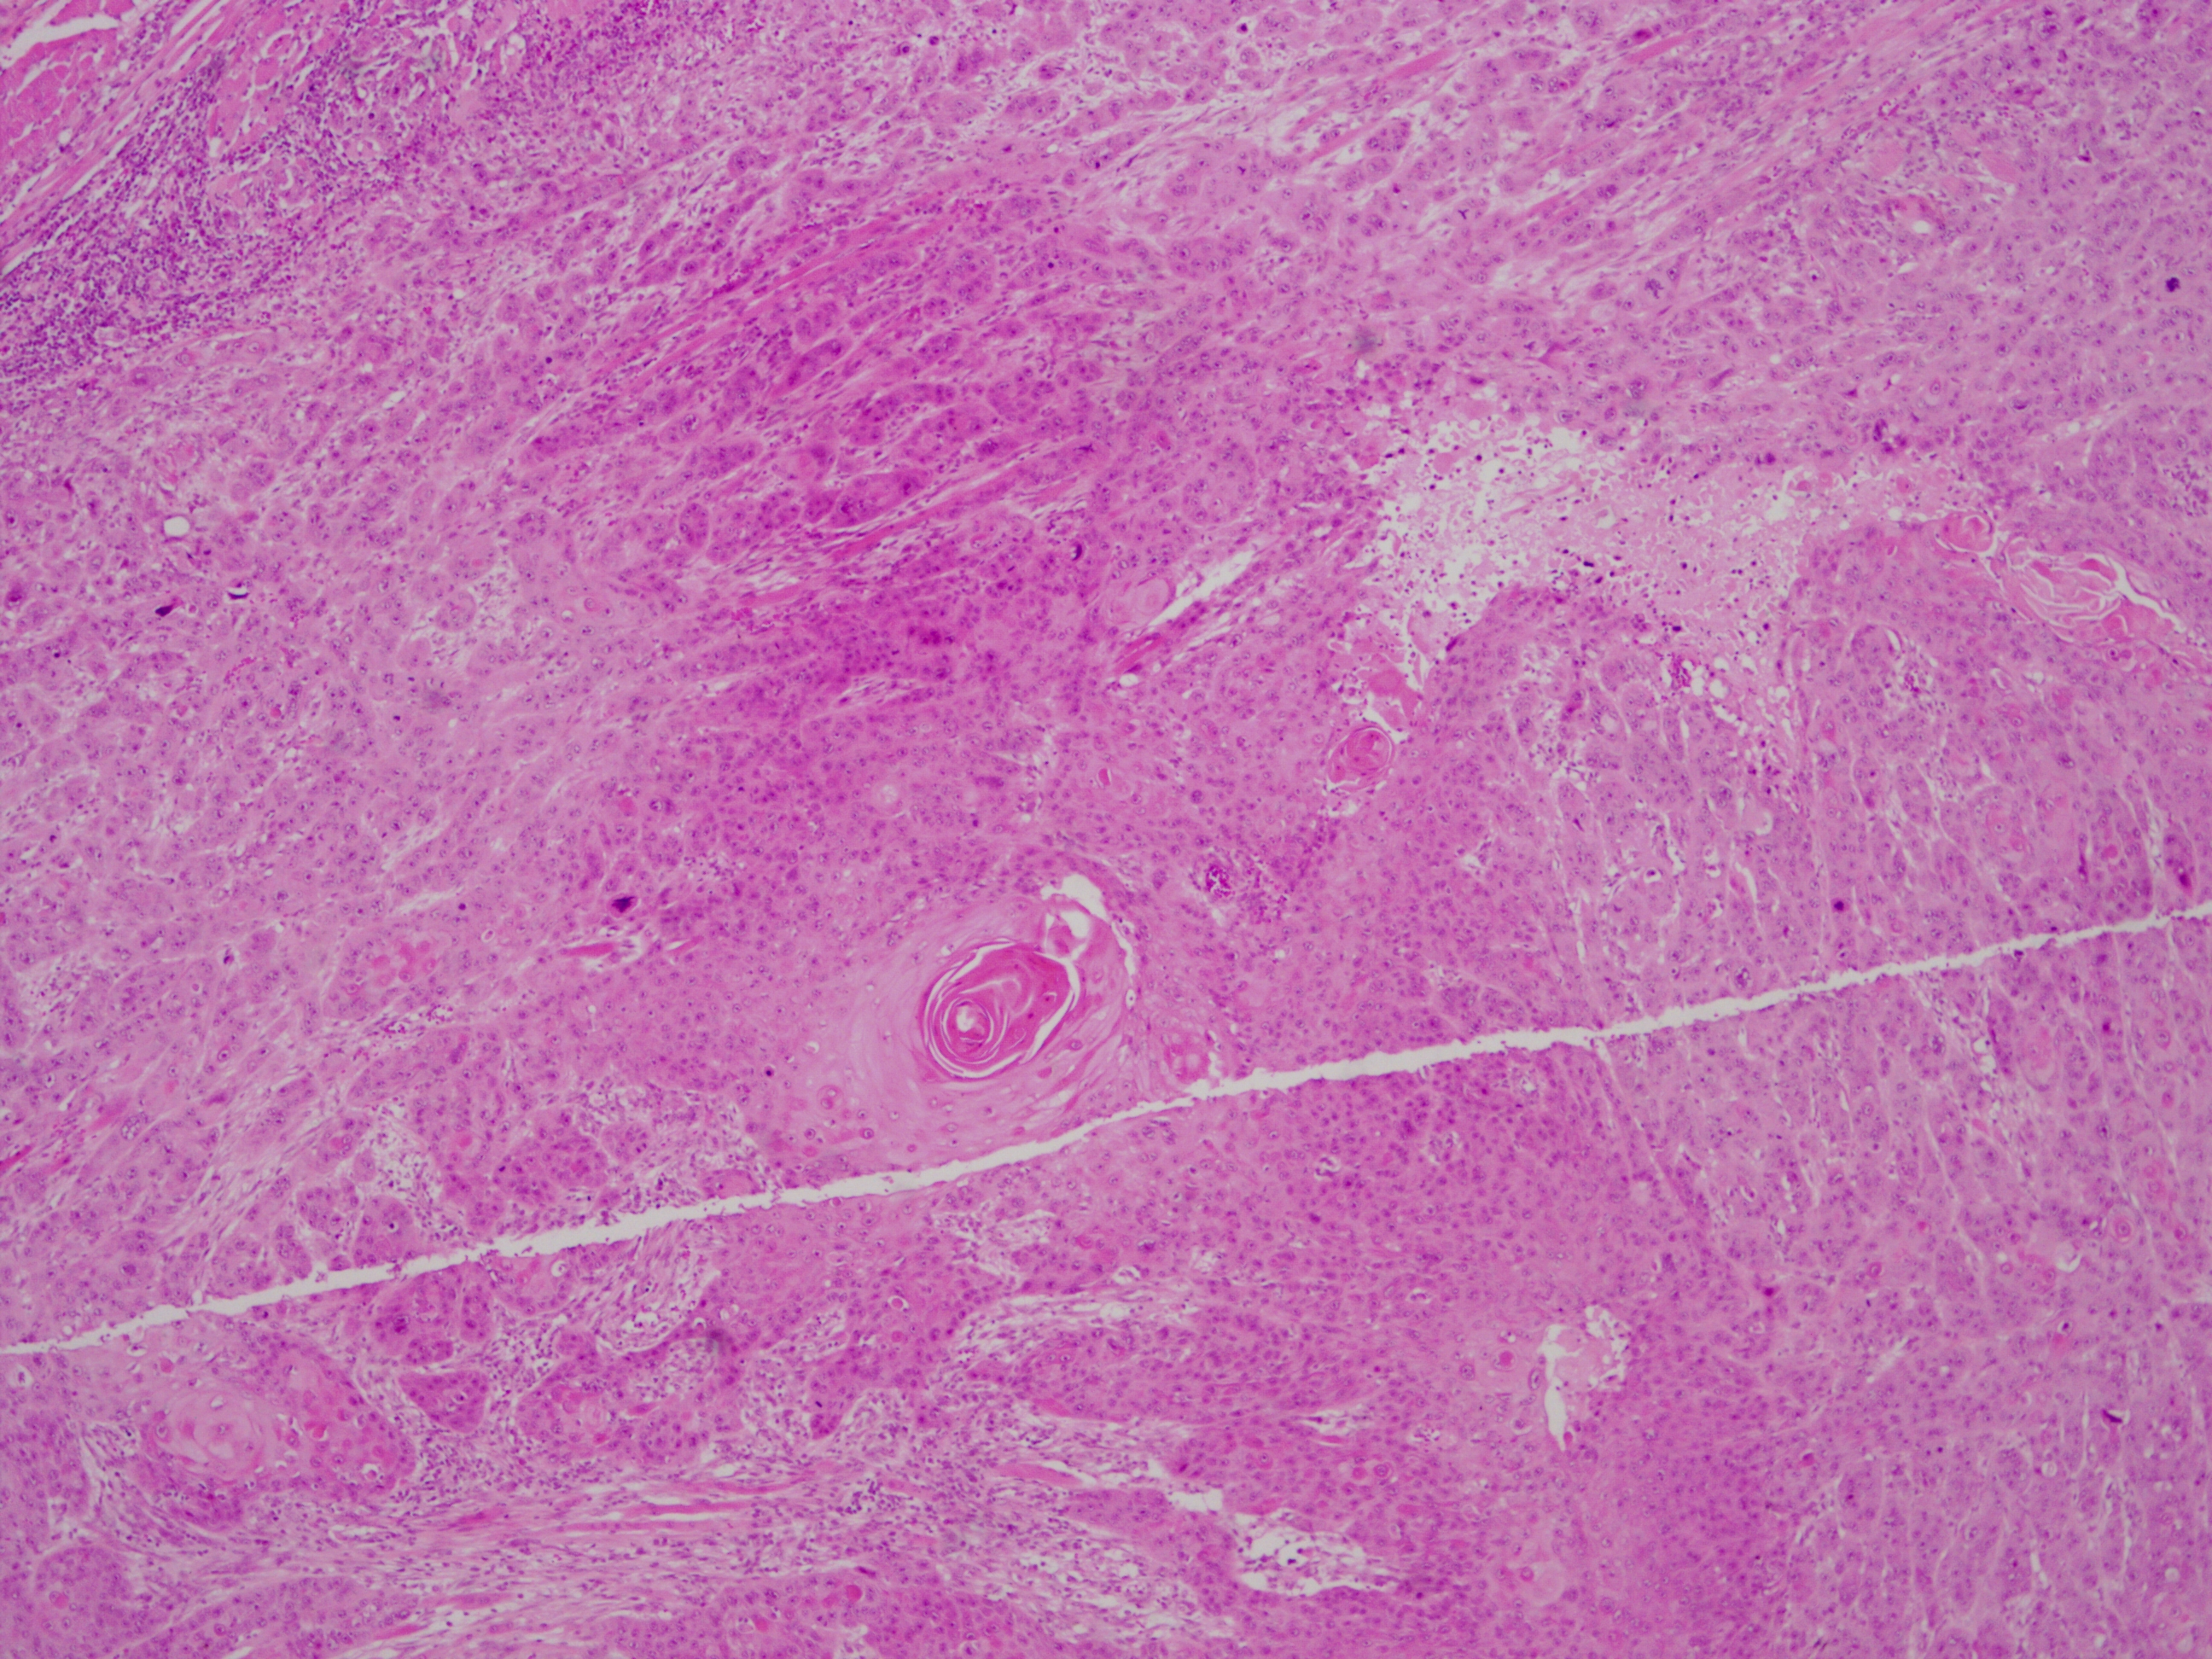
(H&E, total magnification 40×)
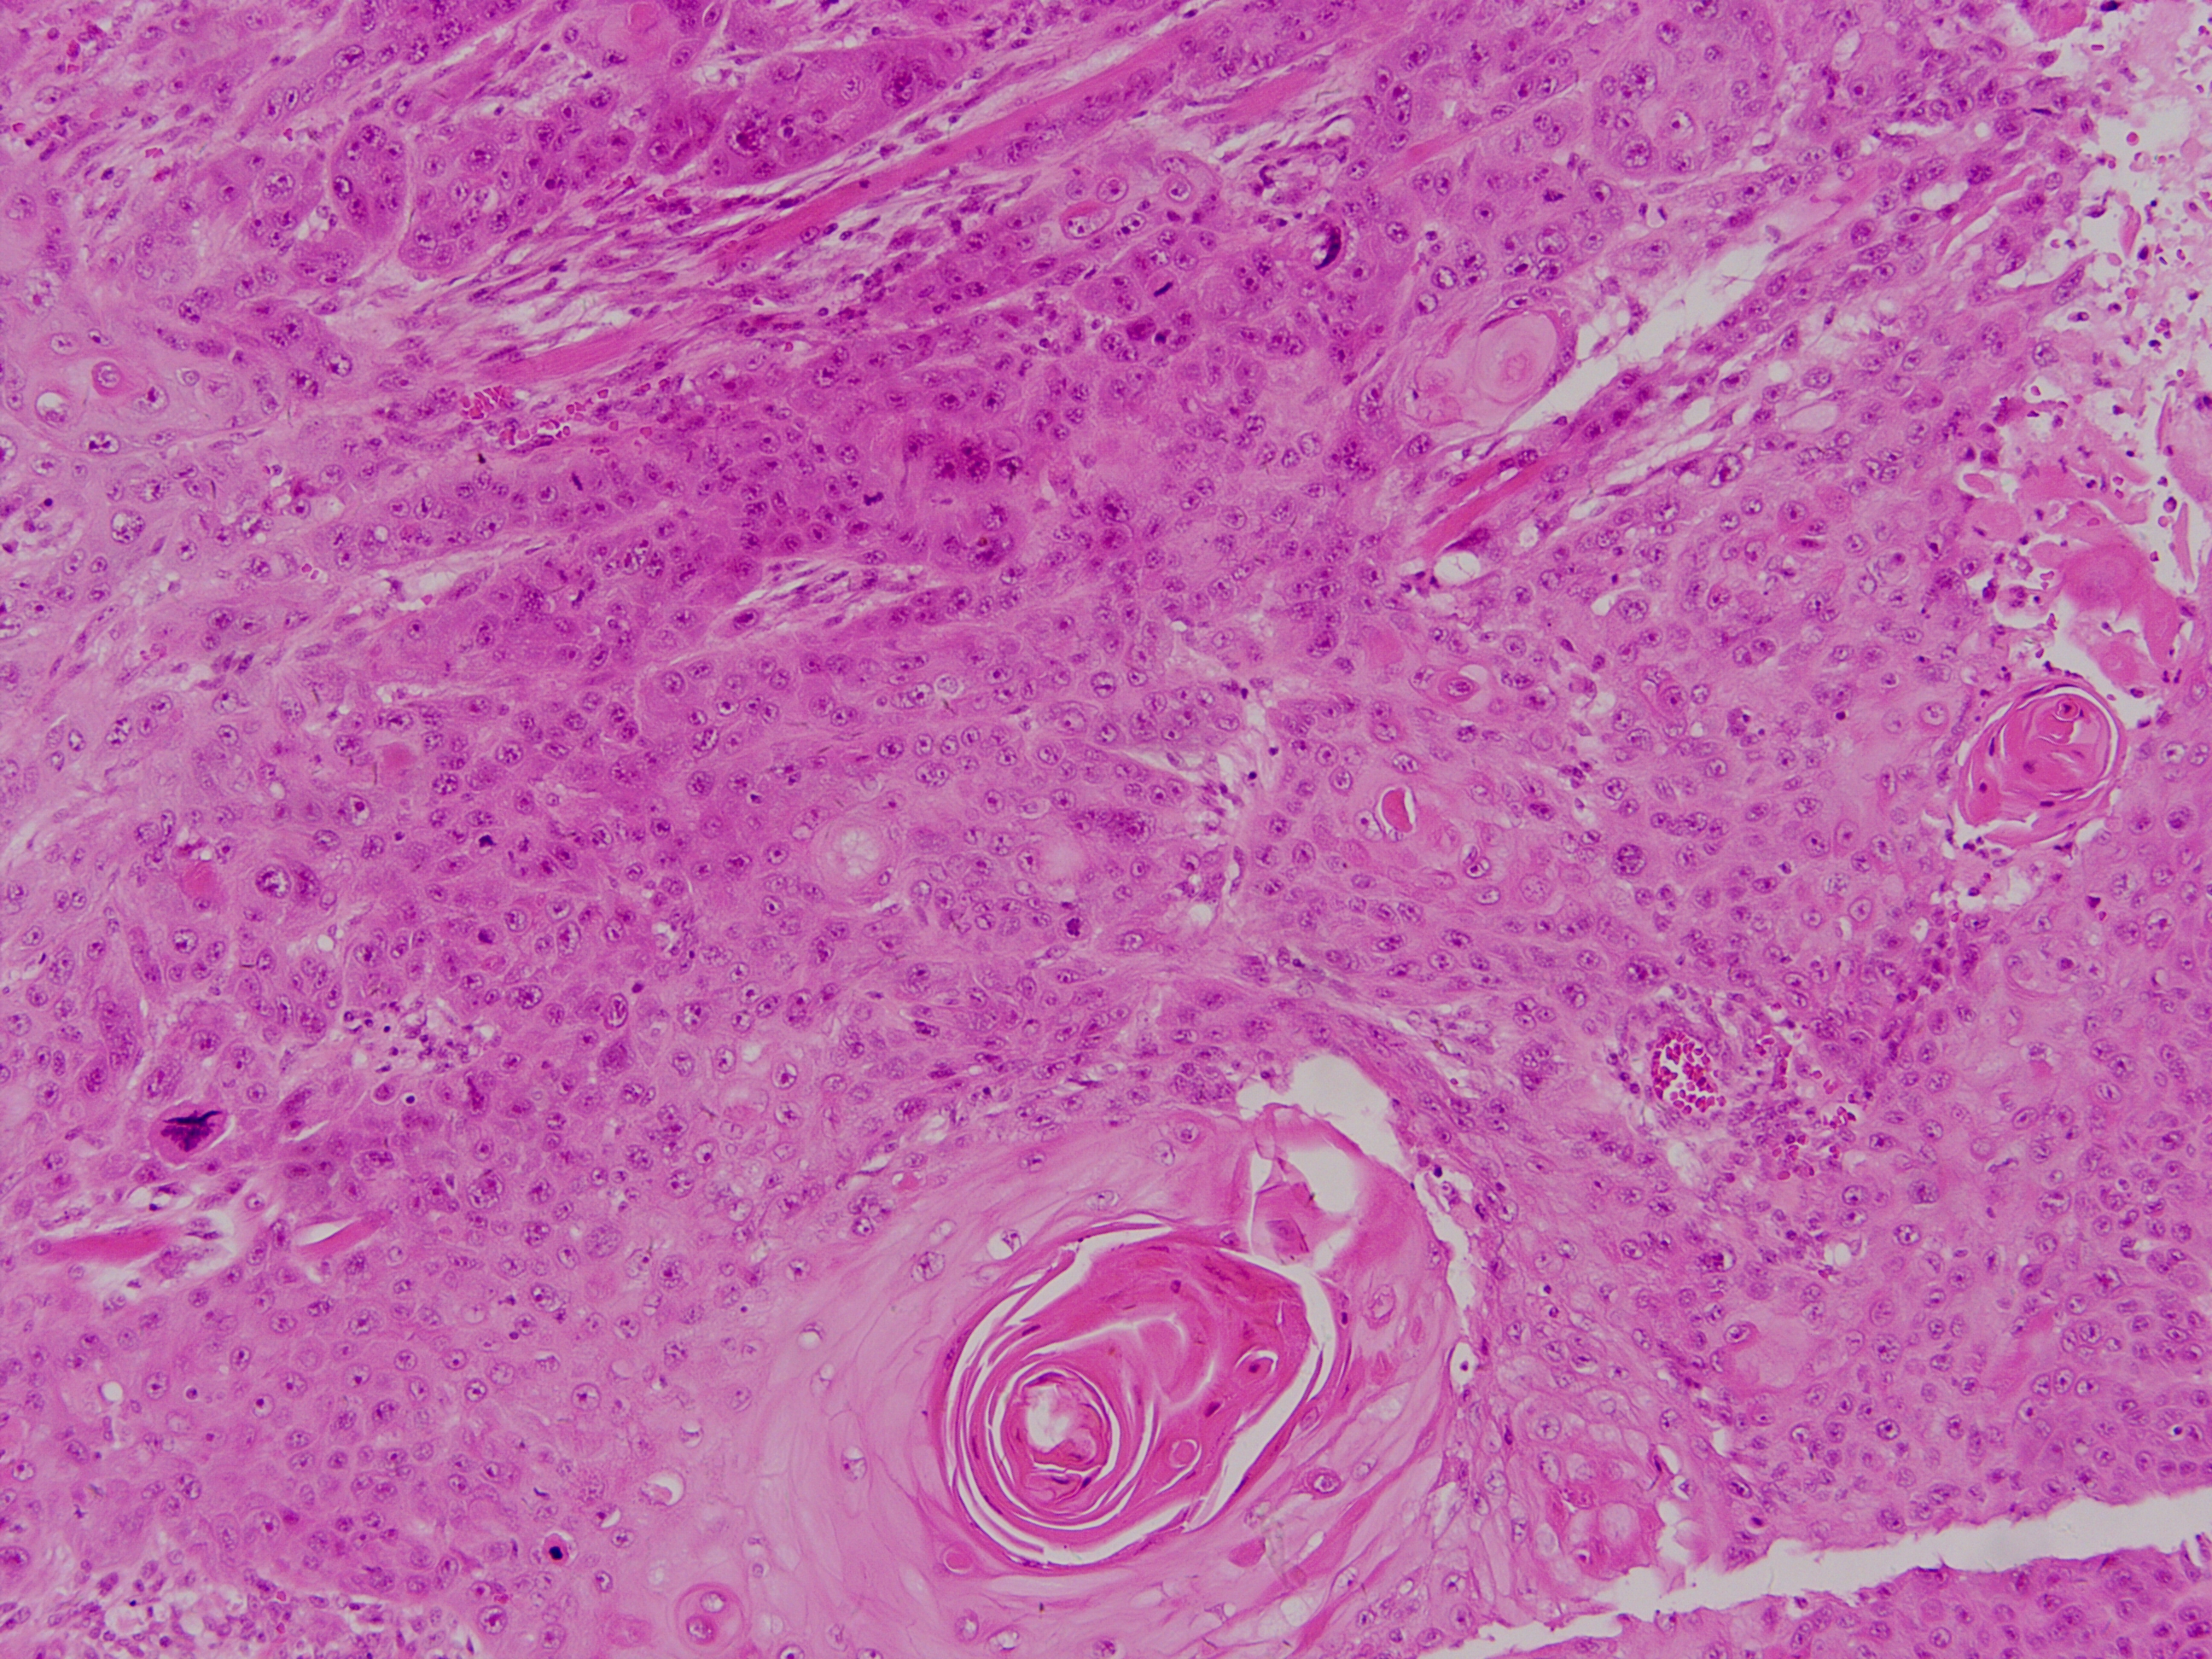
(H&E, total magnification 100×)
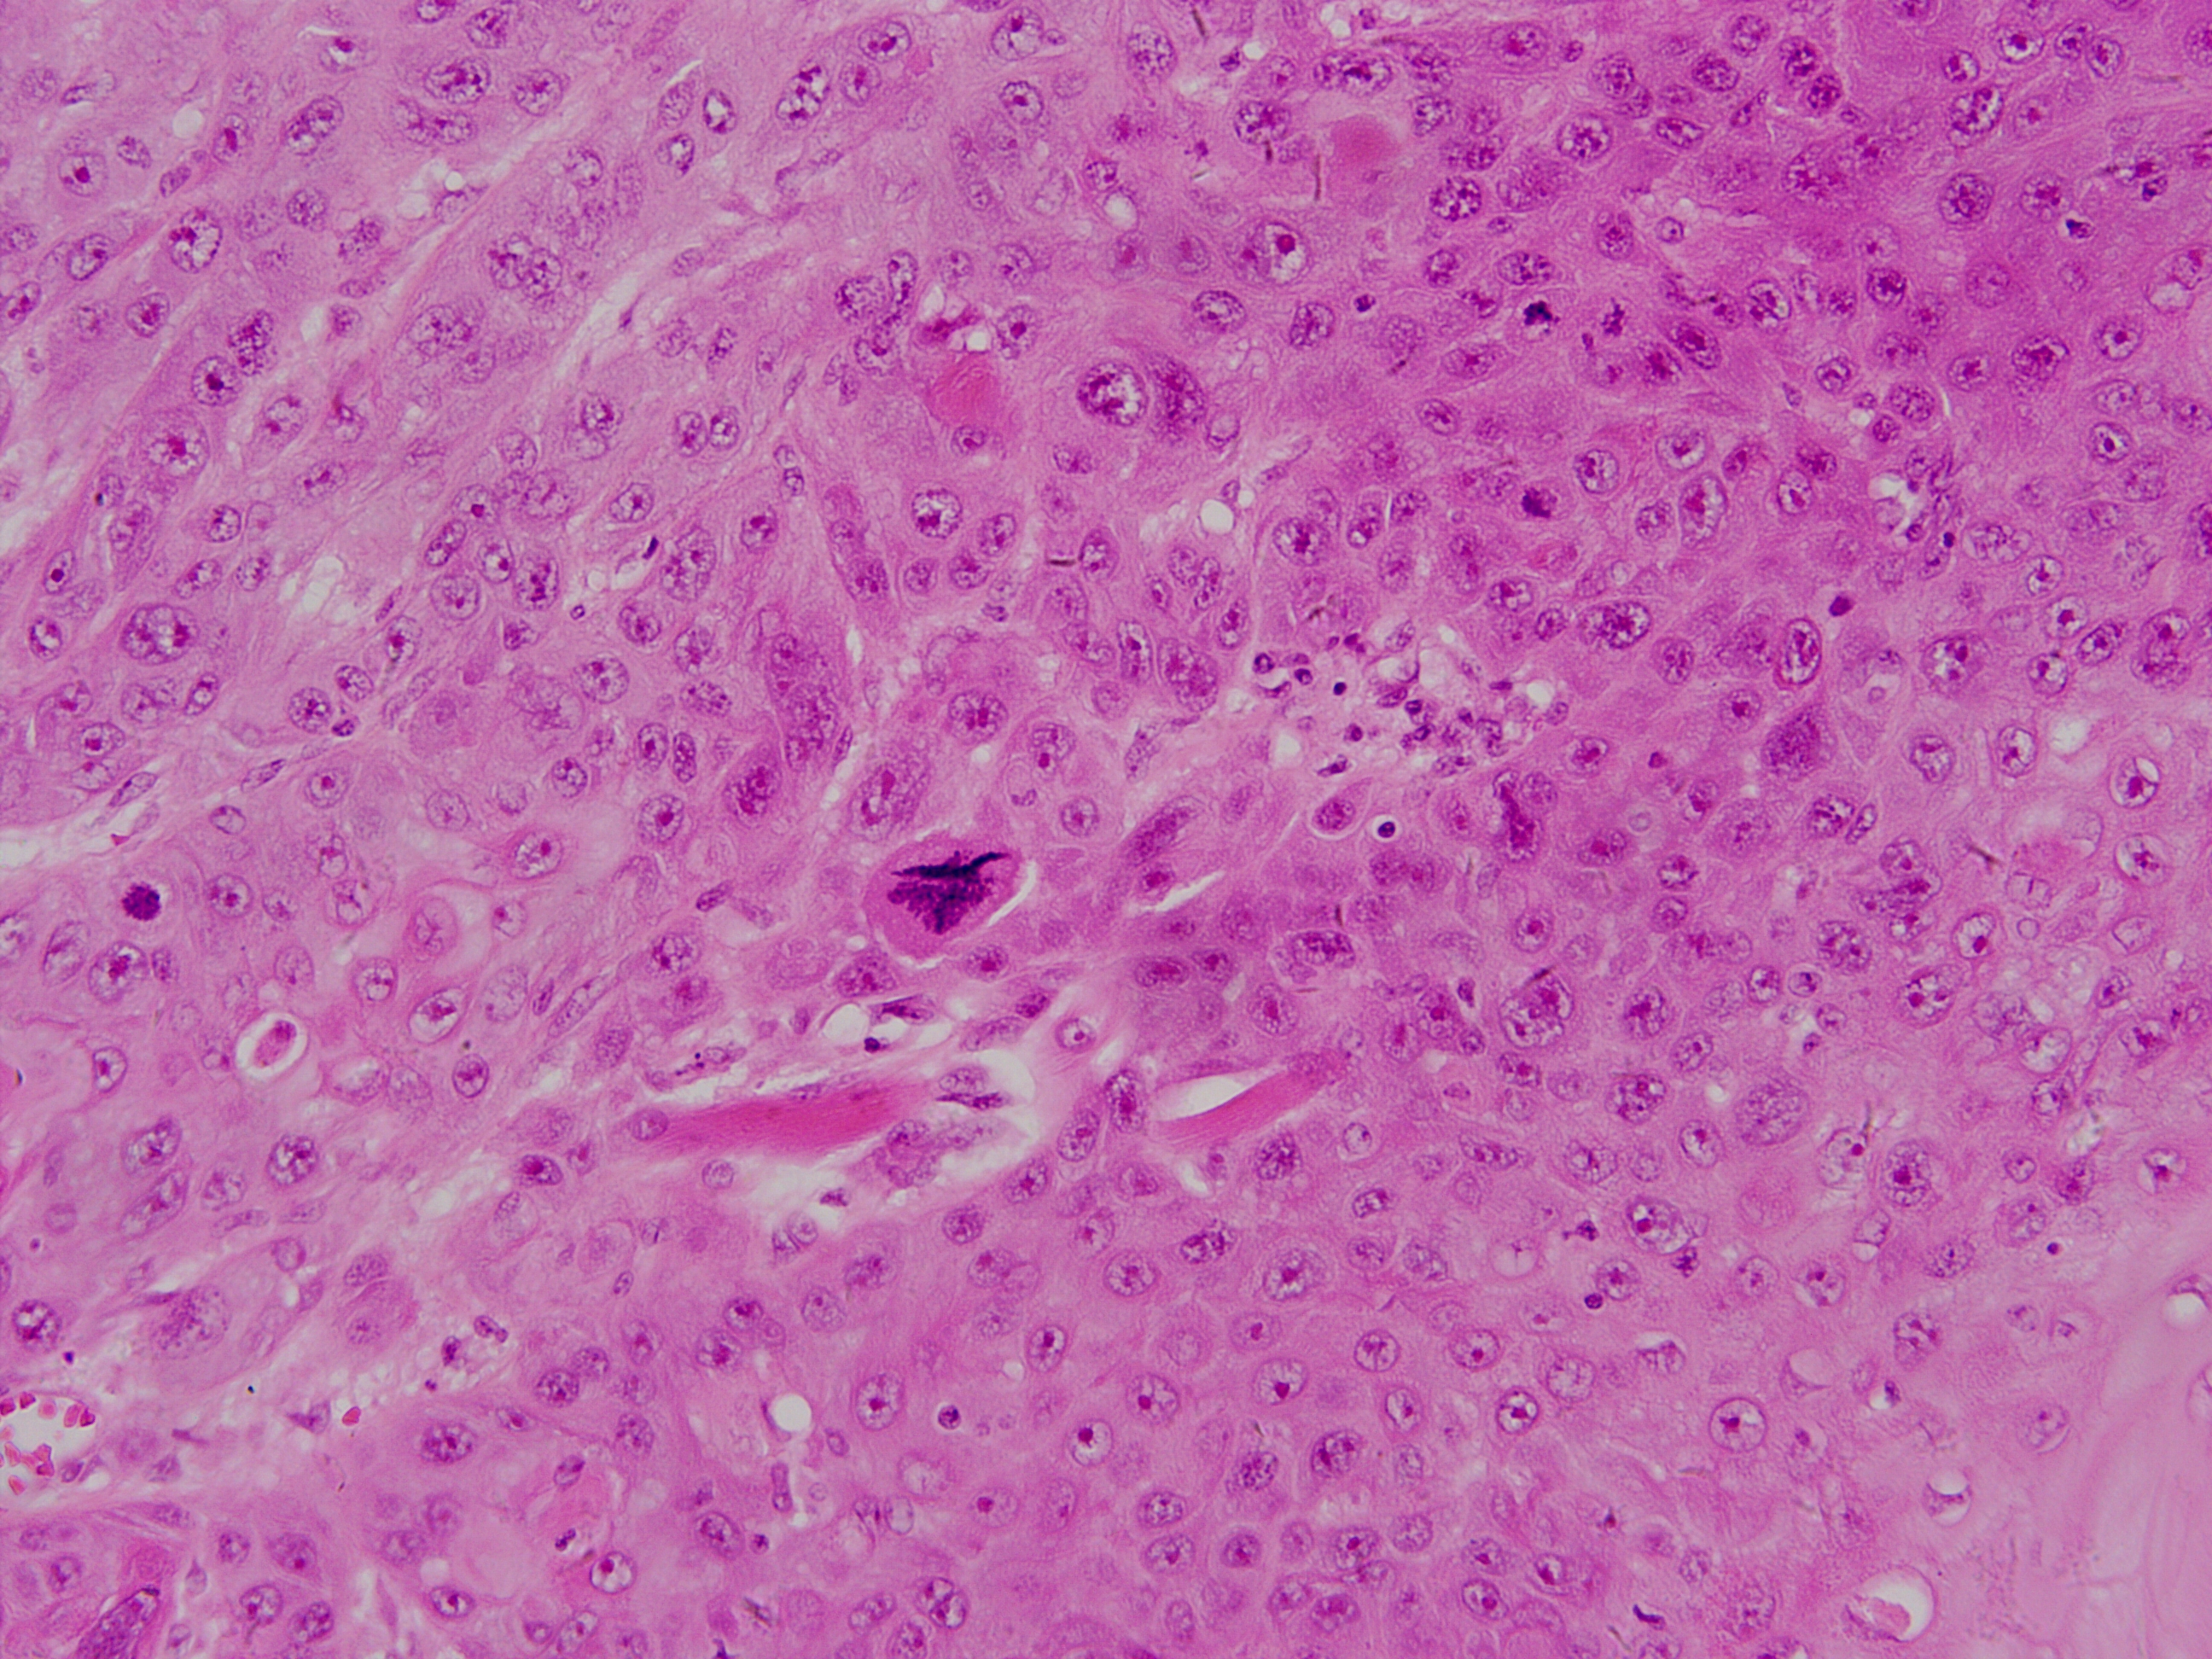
(H&E, total magnification 200×)
H&E-stained tissue from a patient who had surgery for a lesion of the tongue. The photos show the core of the tumor.
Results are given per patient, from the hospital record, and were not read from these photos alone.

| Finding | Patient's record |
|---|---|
| Diagnosis | oral squamous cell carcinoma |
| Tumor differentiation | moderately differentiated |
| Intravascular tumor emboli | not recorded |
| Perineural invasion (PNI) | present |
| Lymph node metastasis | not recorded |
| Resection margin | negative |